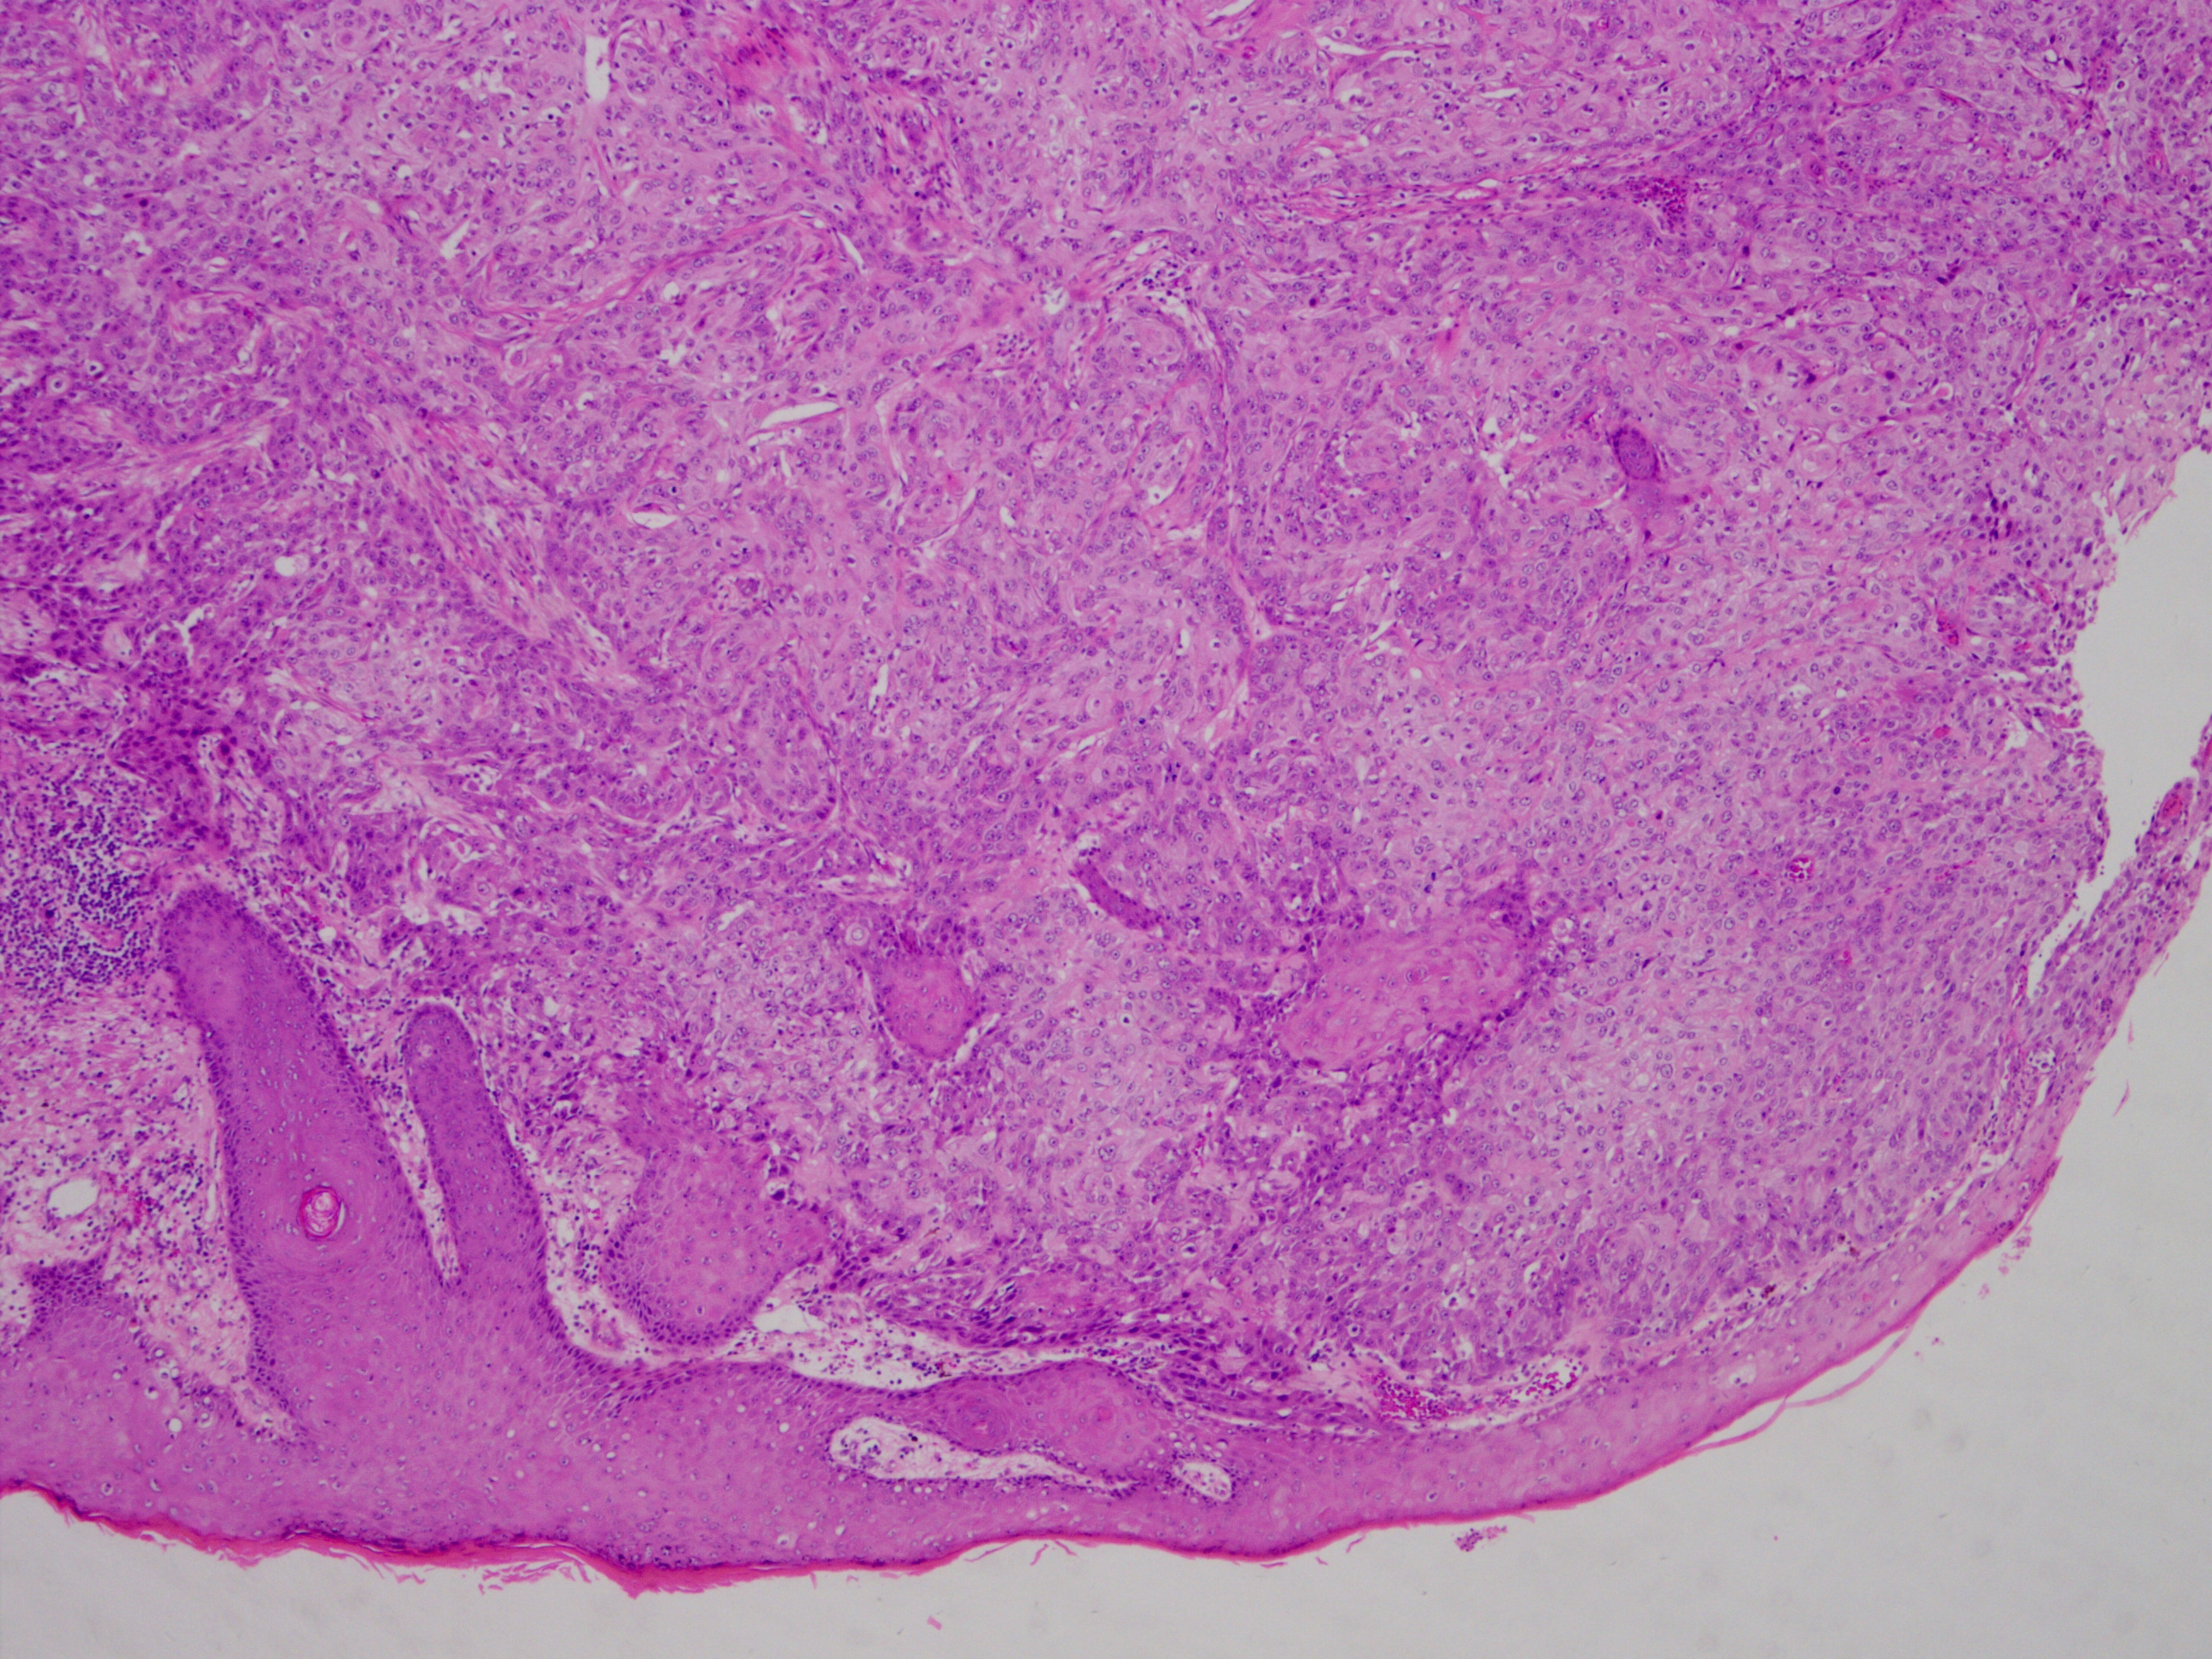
Above: 4× objective.
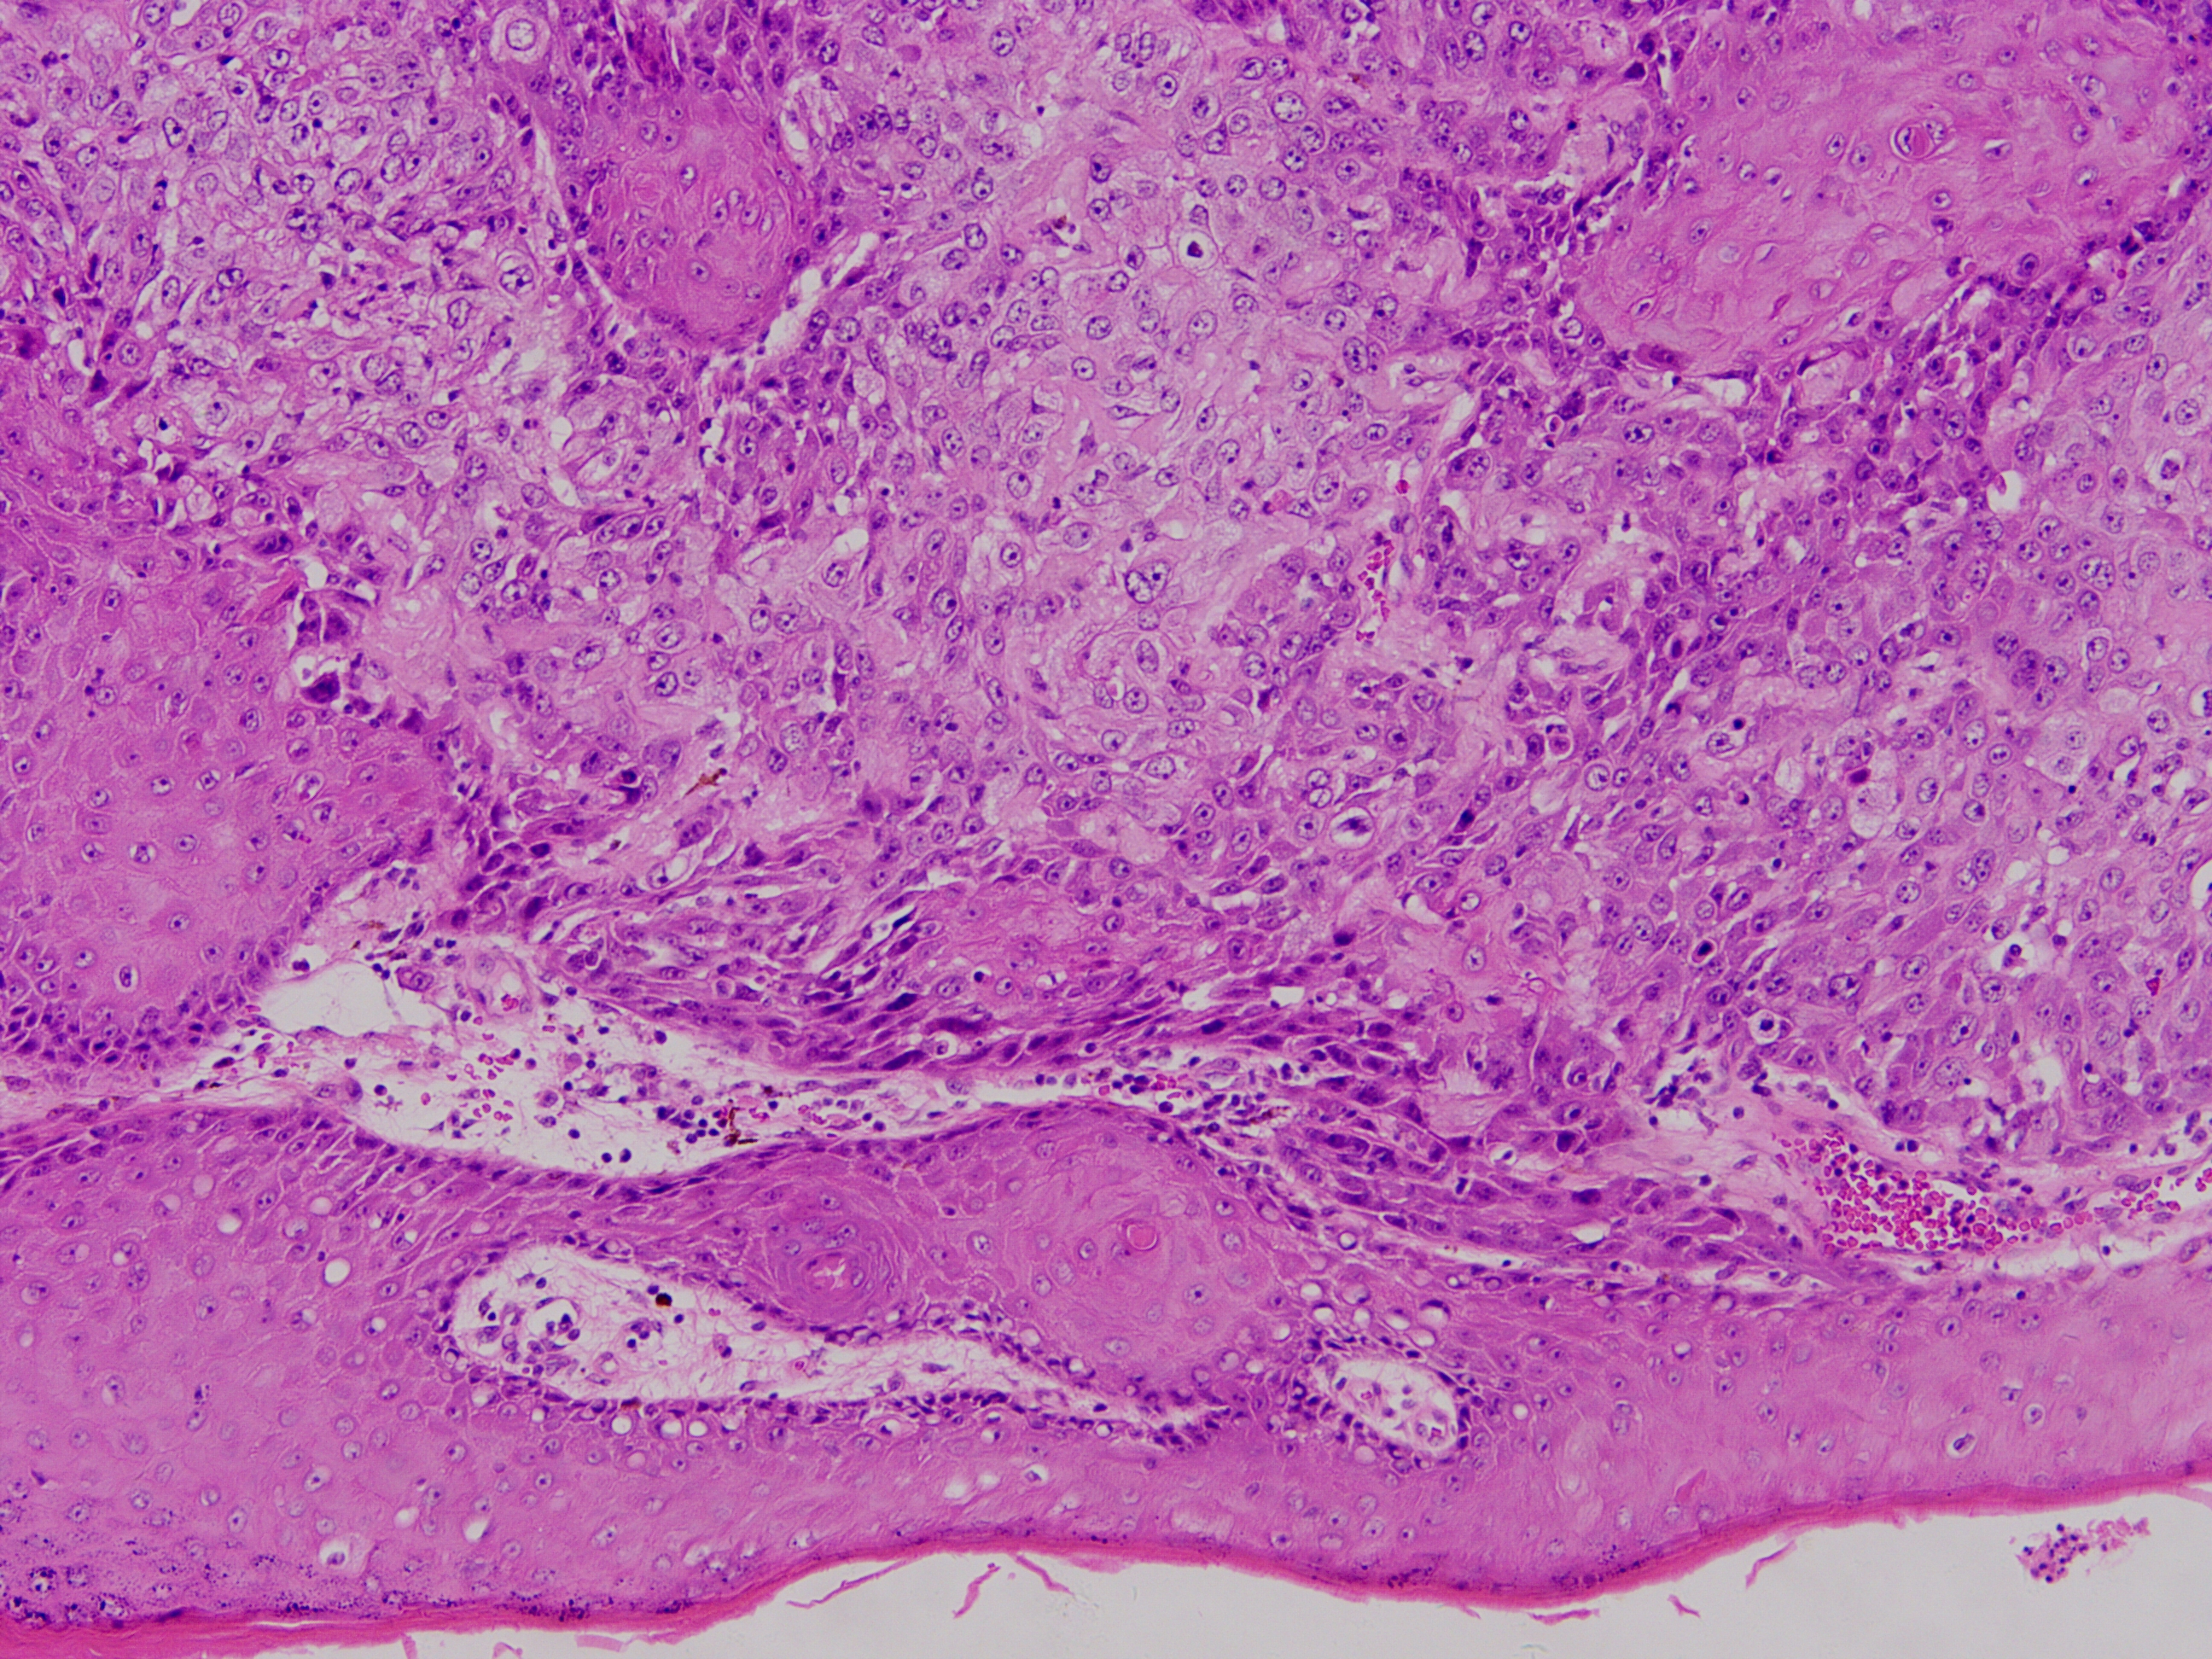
Above: 10× objective.
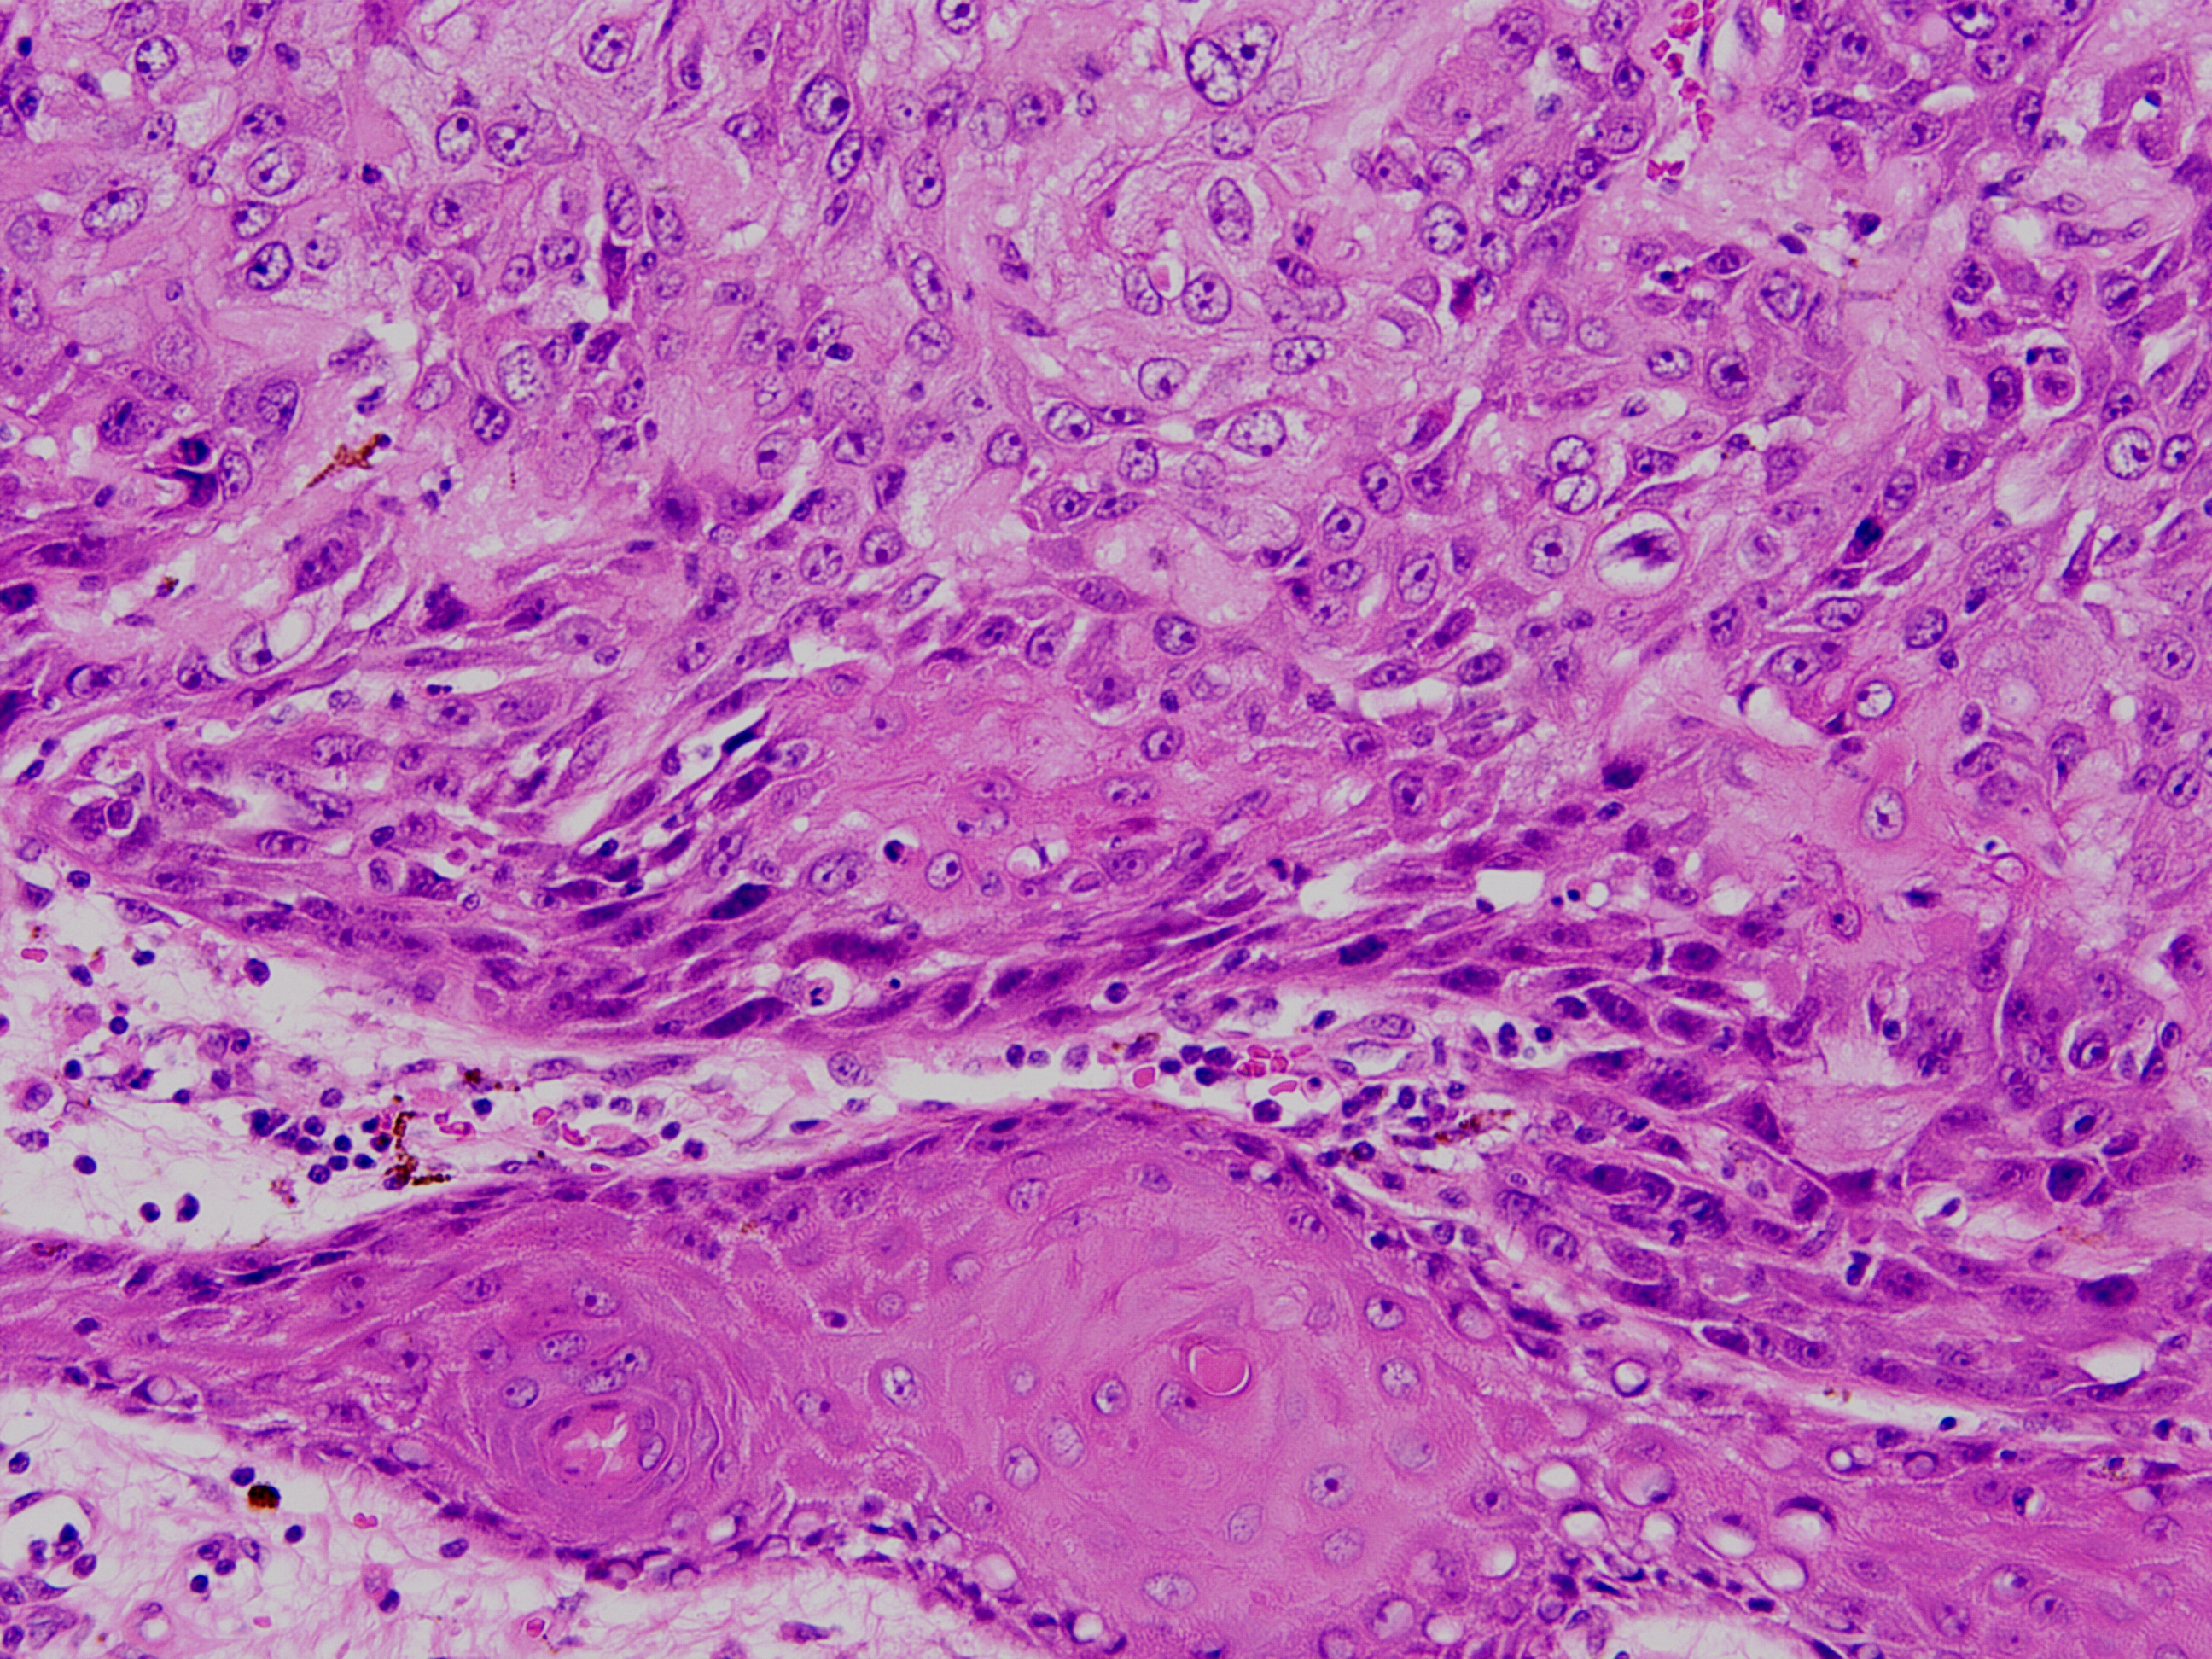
Above: 20× objective.
H&E-stained tissue from a patient who had surgery for a lesion of the oral cavity or oropharynx. The photos show the lesion.
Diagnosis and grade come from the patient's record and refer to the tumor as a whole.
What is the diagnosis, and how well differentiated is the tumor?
Squamous cell carcinoma, moderately differentiated.